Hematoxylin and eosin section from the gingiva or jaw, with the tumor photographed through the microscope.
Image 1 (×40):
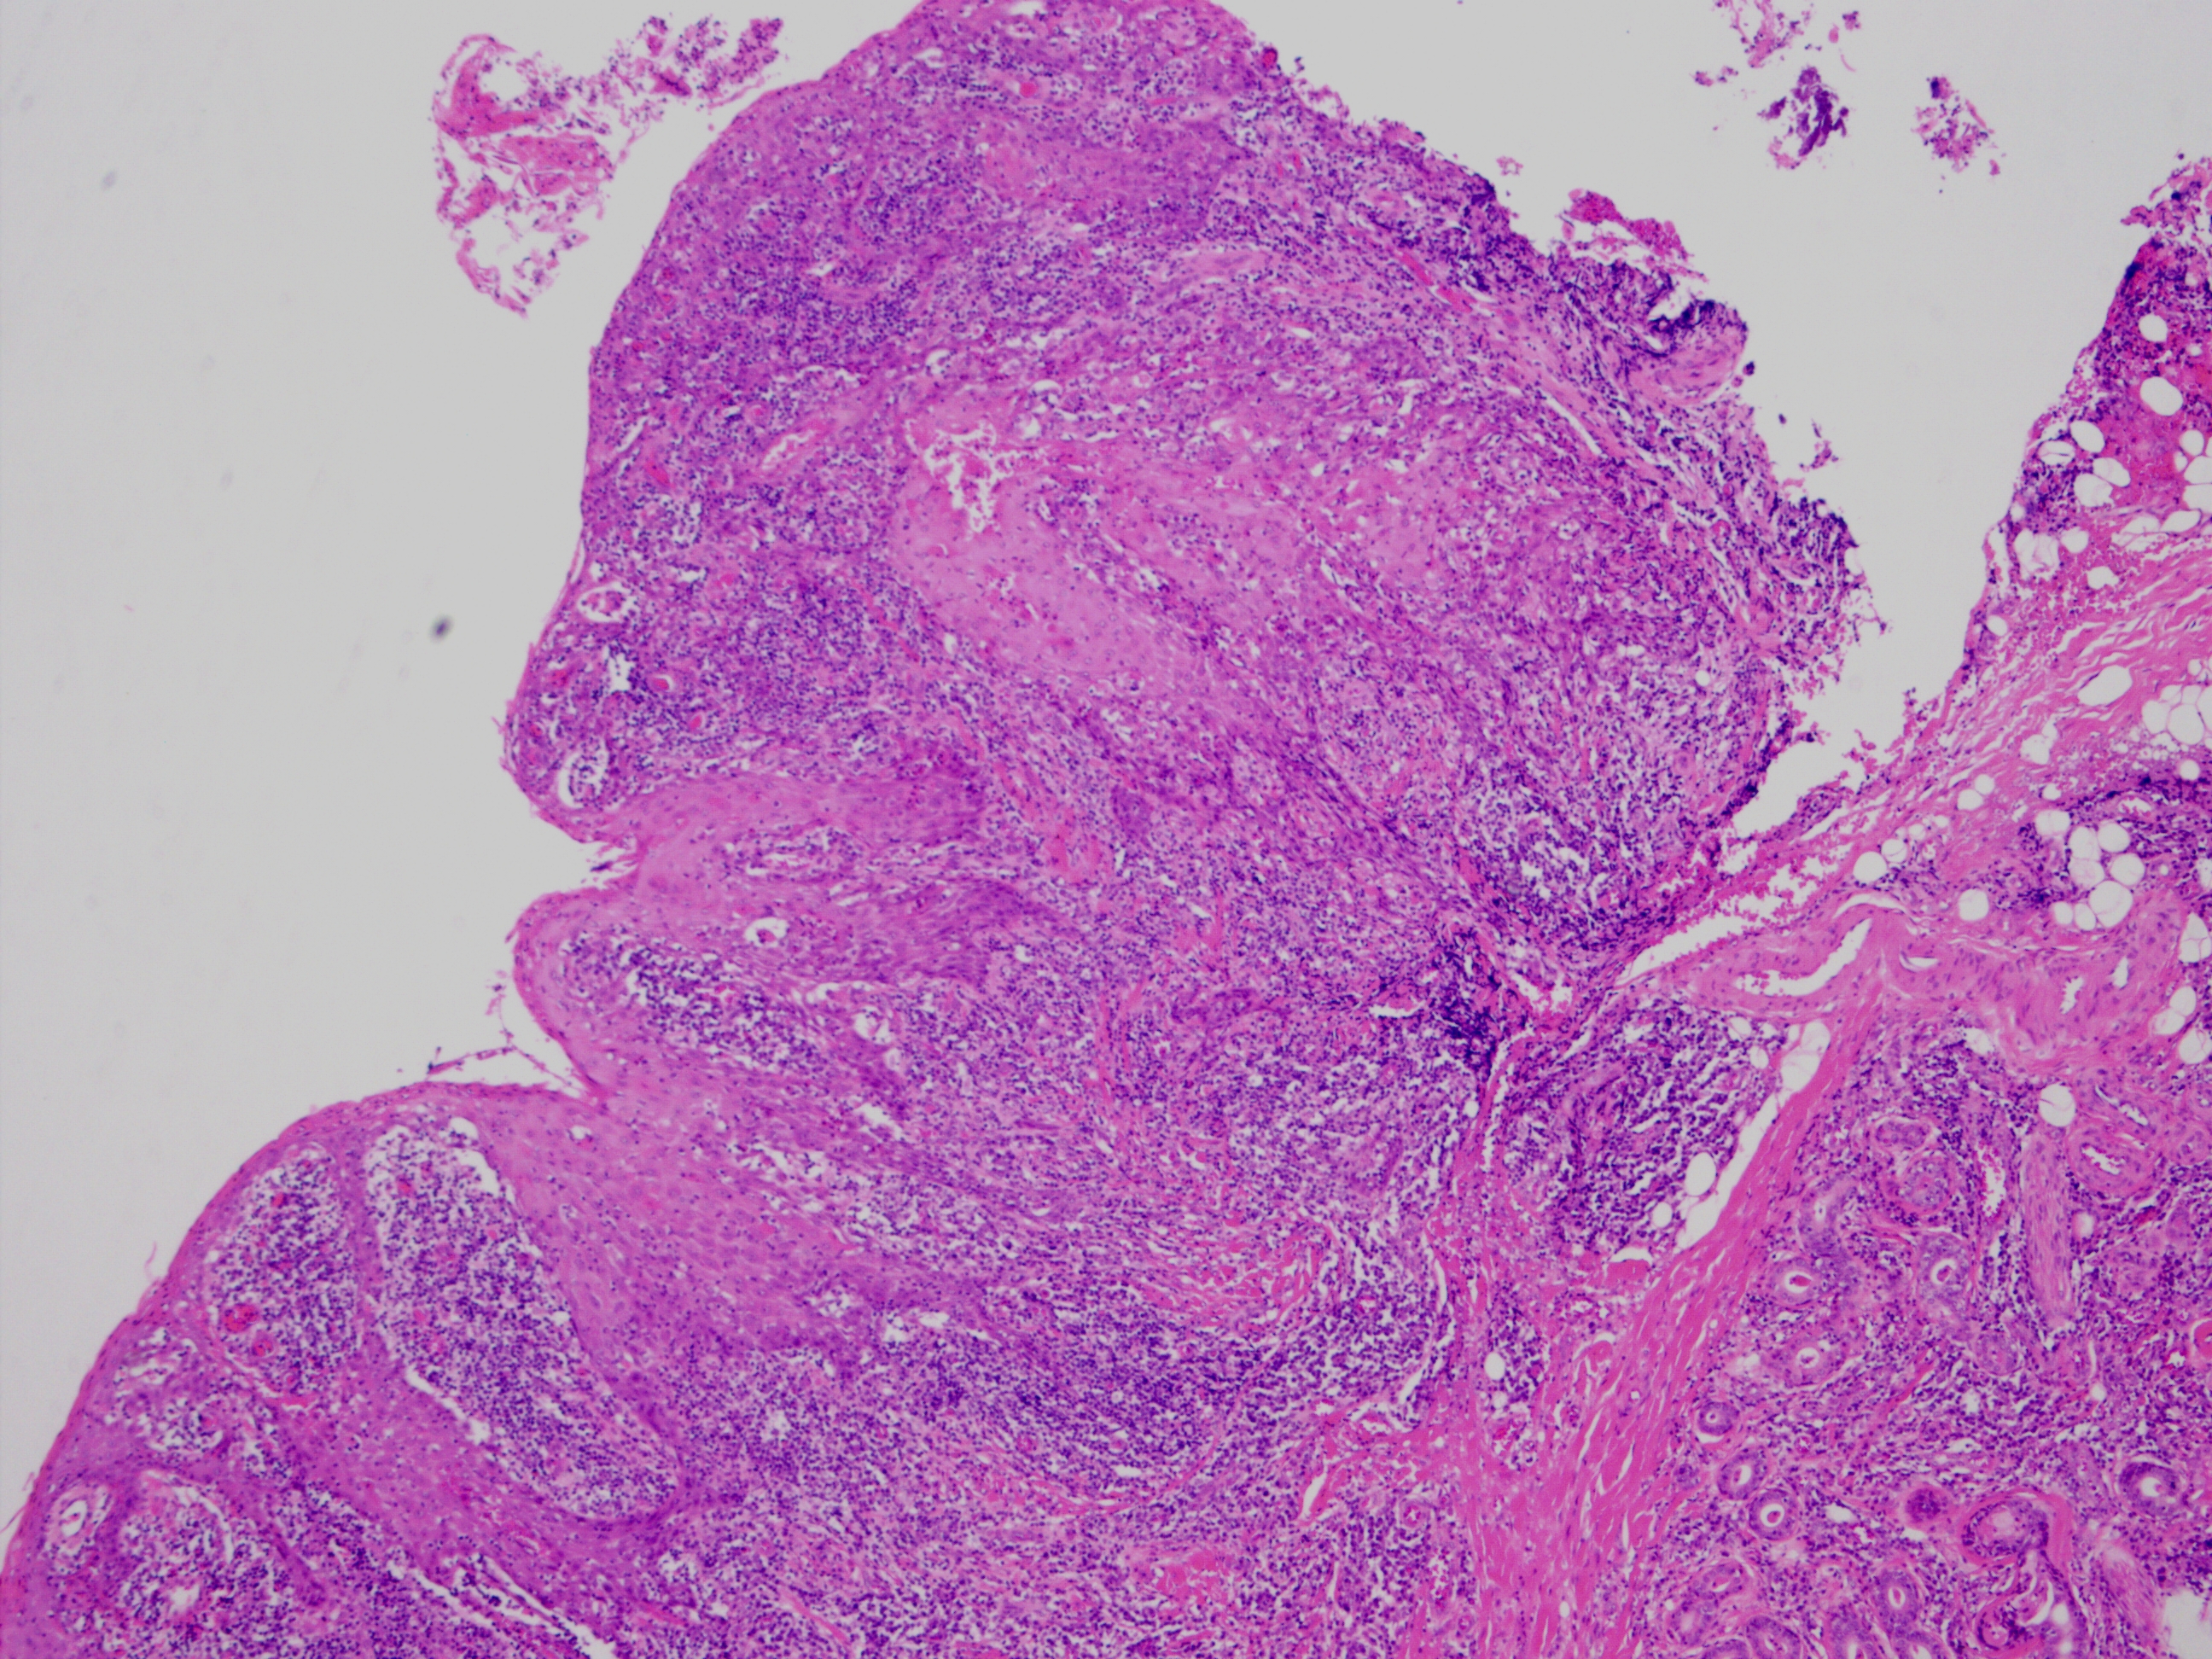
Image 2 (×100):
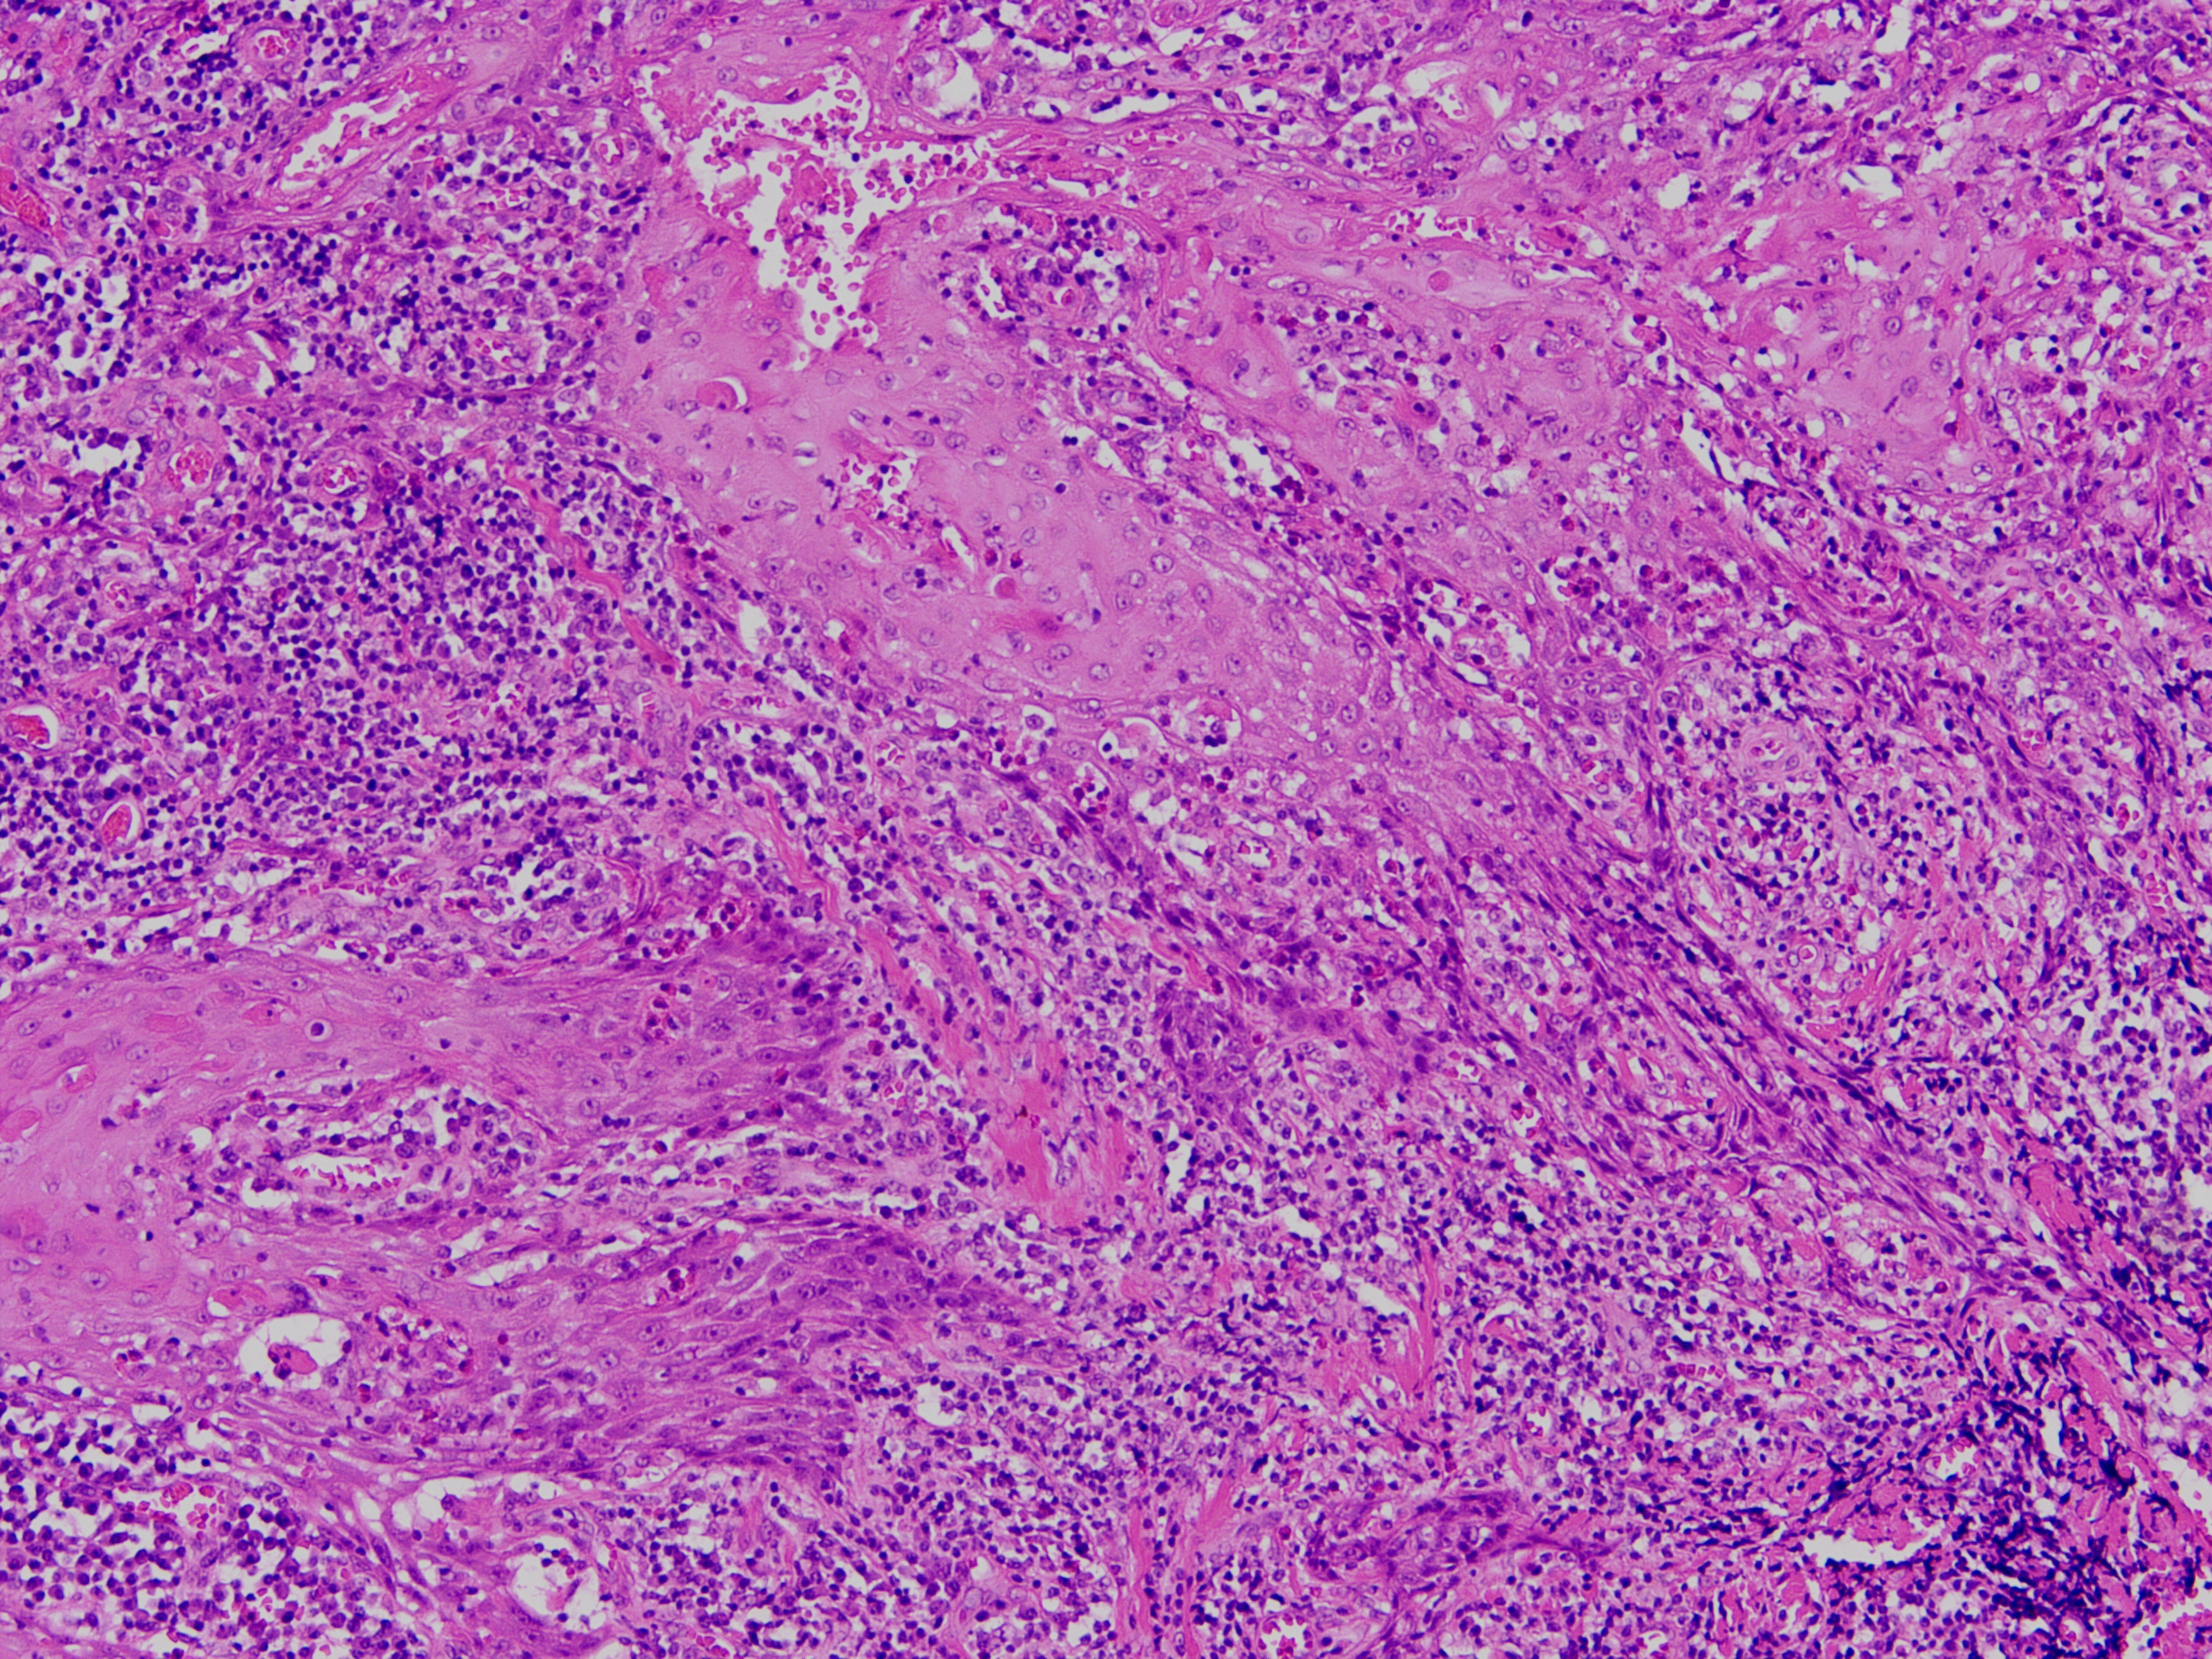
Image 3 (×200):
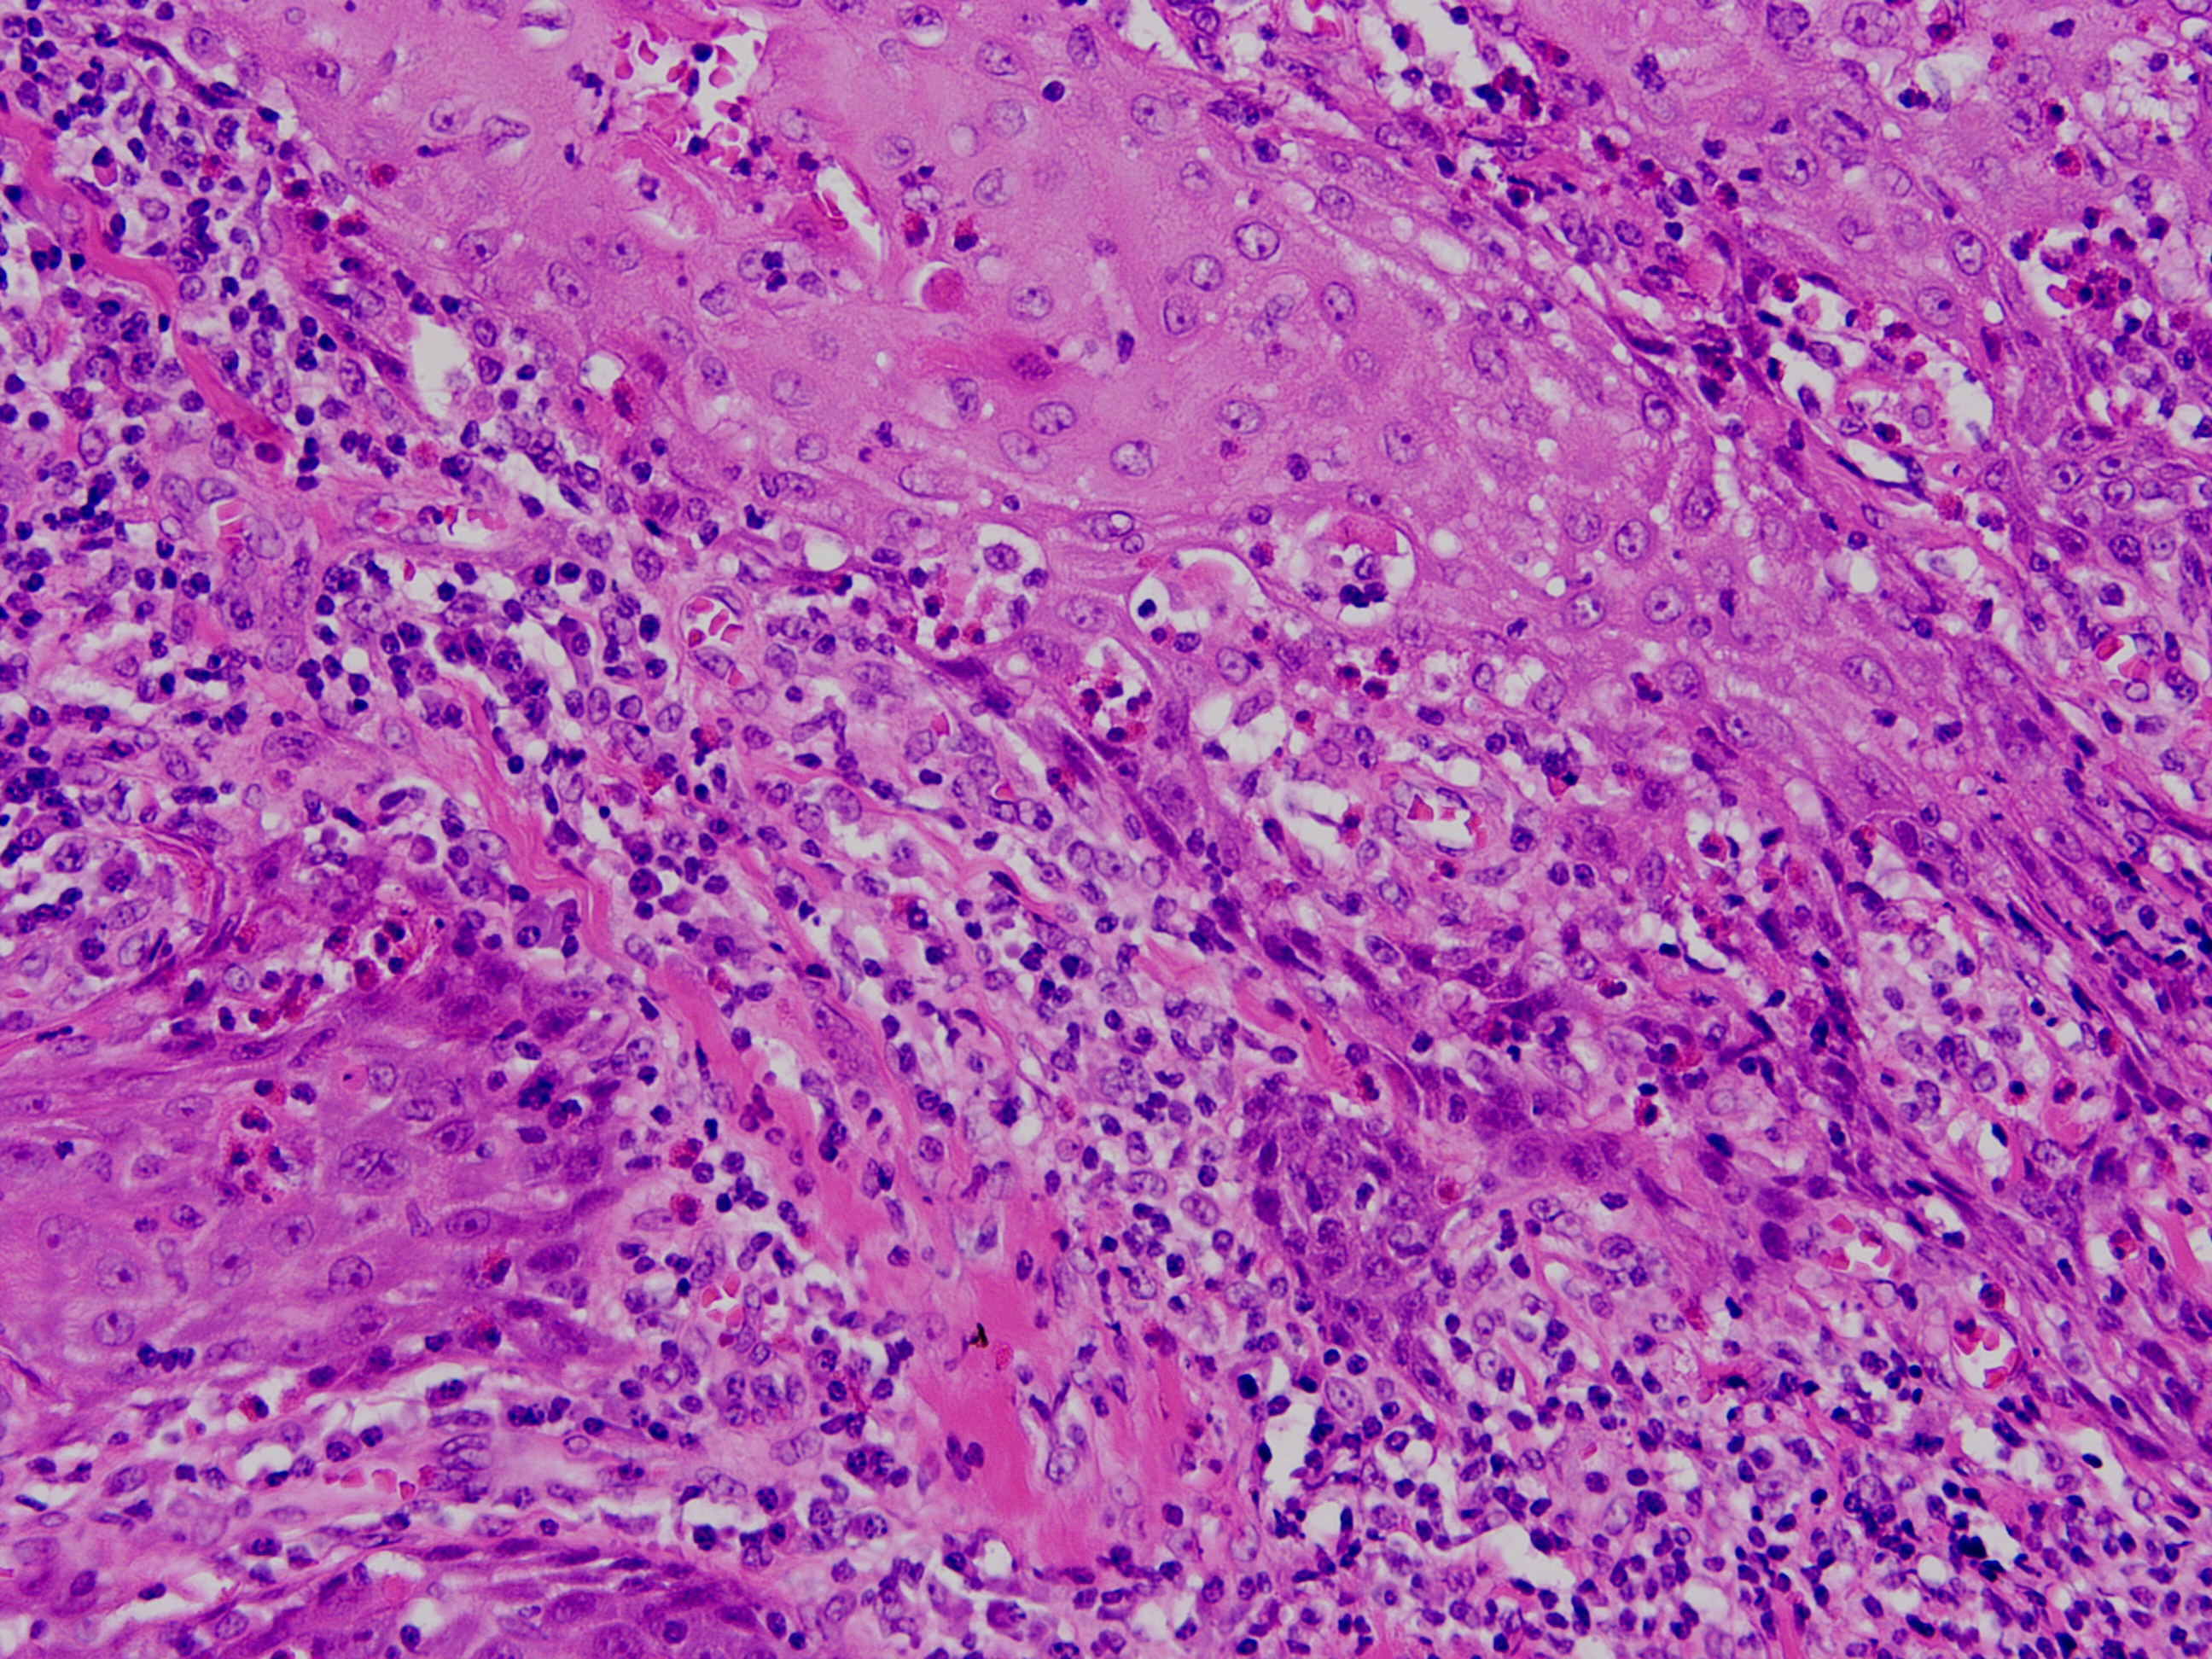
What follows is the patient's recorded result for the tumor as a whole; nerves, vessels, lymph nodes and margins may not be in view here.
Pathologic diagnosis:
Oral squamous cell carcinoma, moderately differentiated.
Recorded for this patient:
The record shows no perineural invasion, intravascular tumor emboli or regional lymph node metastasis. The record gives the surgical margin as clear of tumor.